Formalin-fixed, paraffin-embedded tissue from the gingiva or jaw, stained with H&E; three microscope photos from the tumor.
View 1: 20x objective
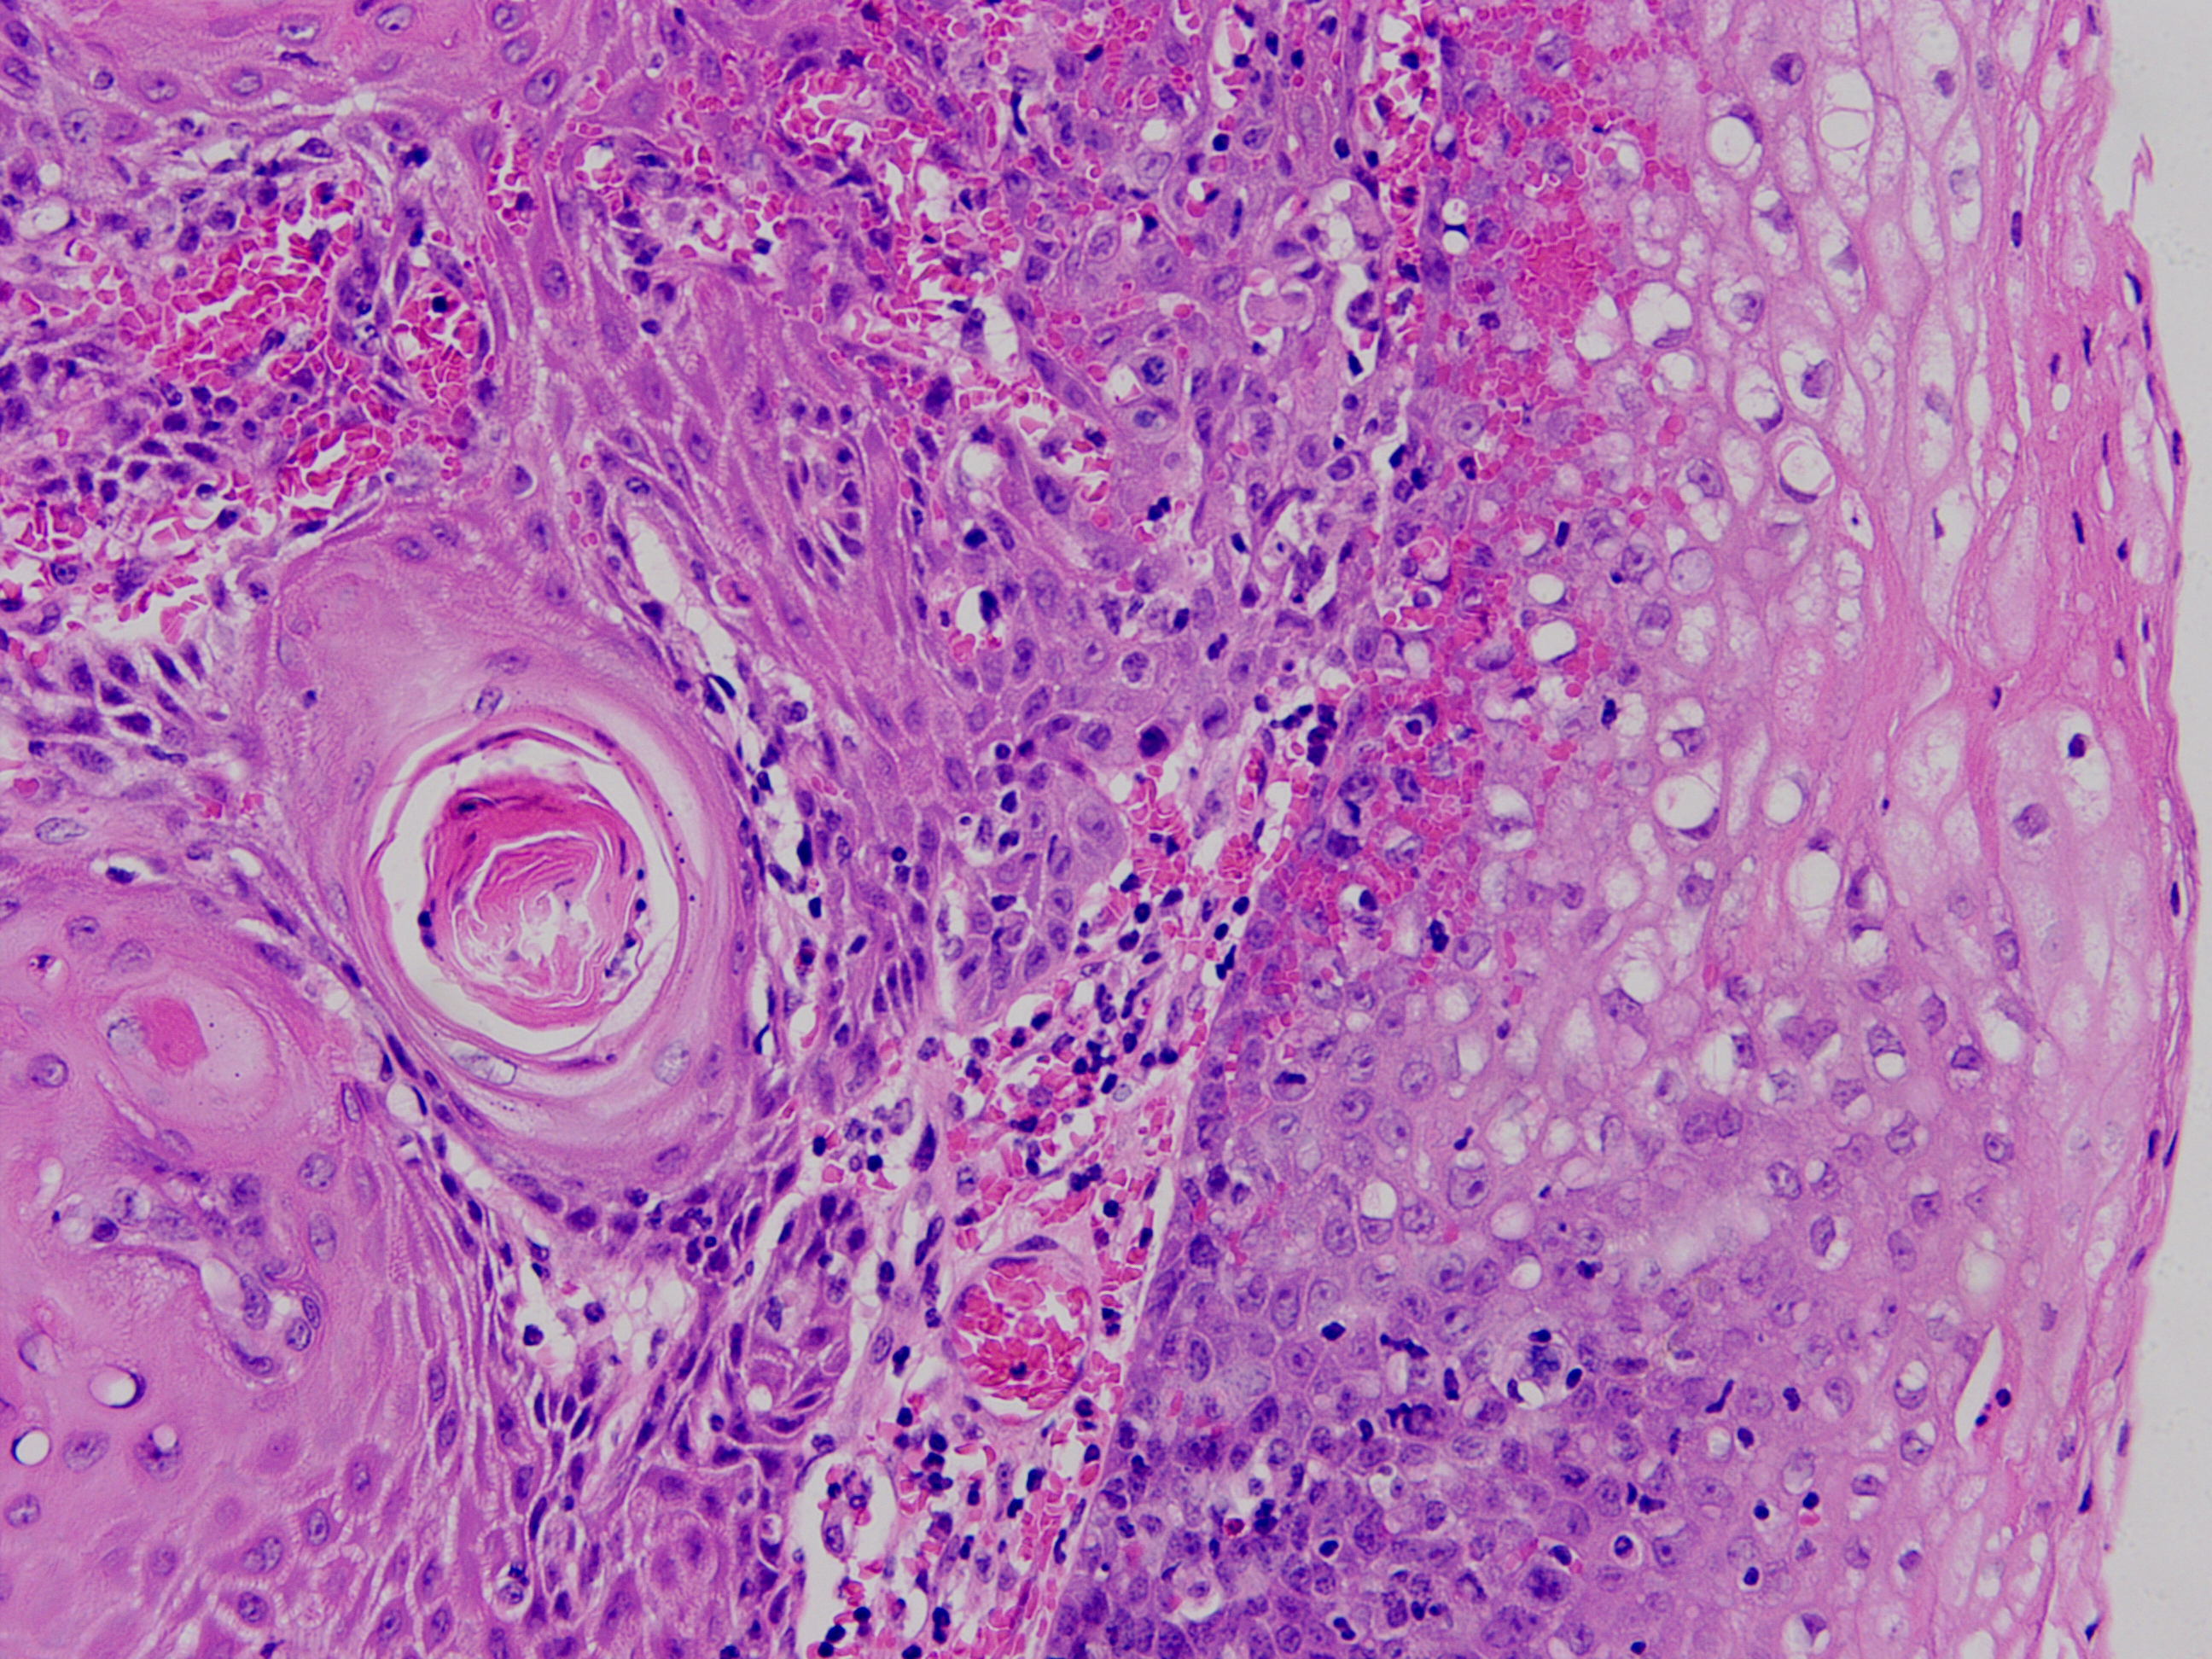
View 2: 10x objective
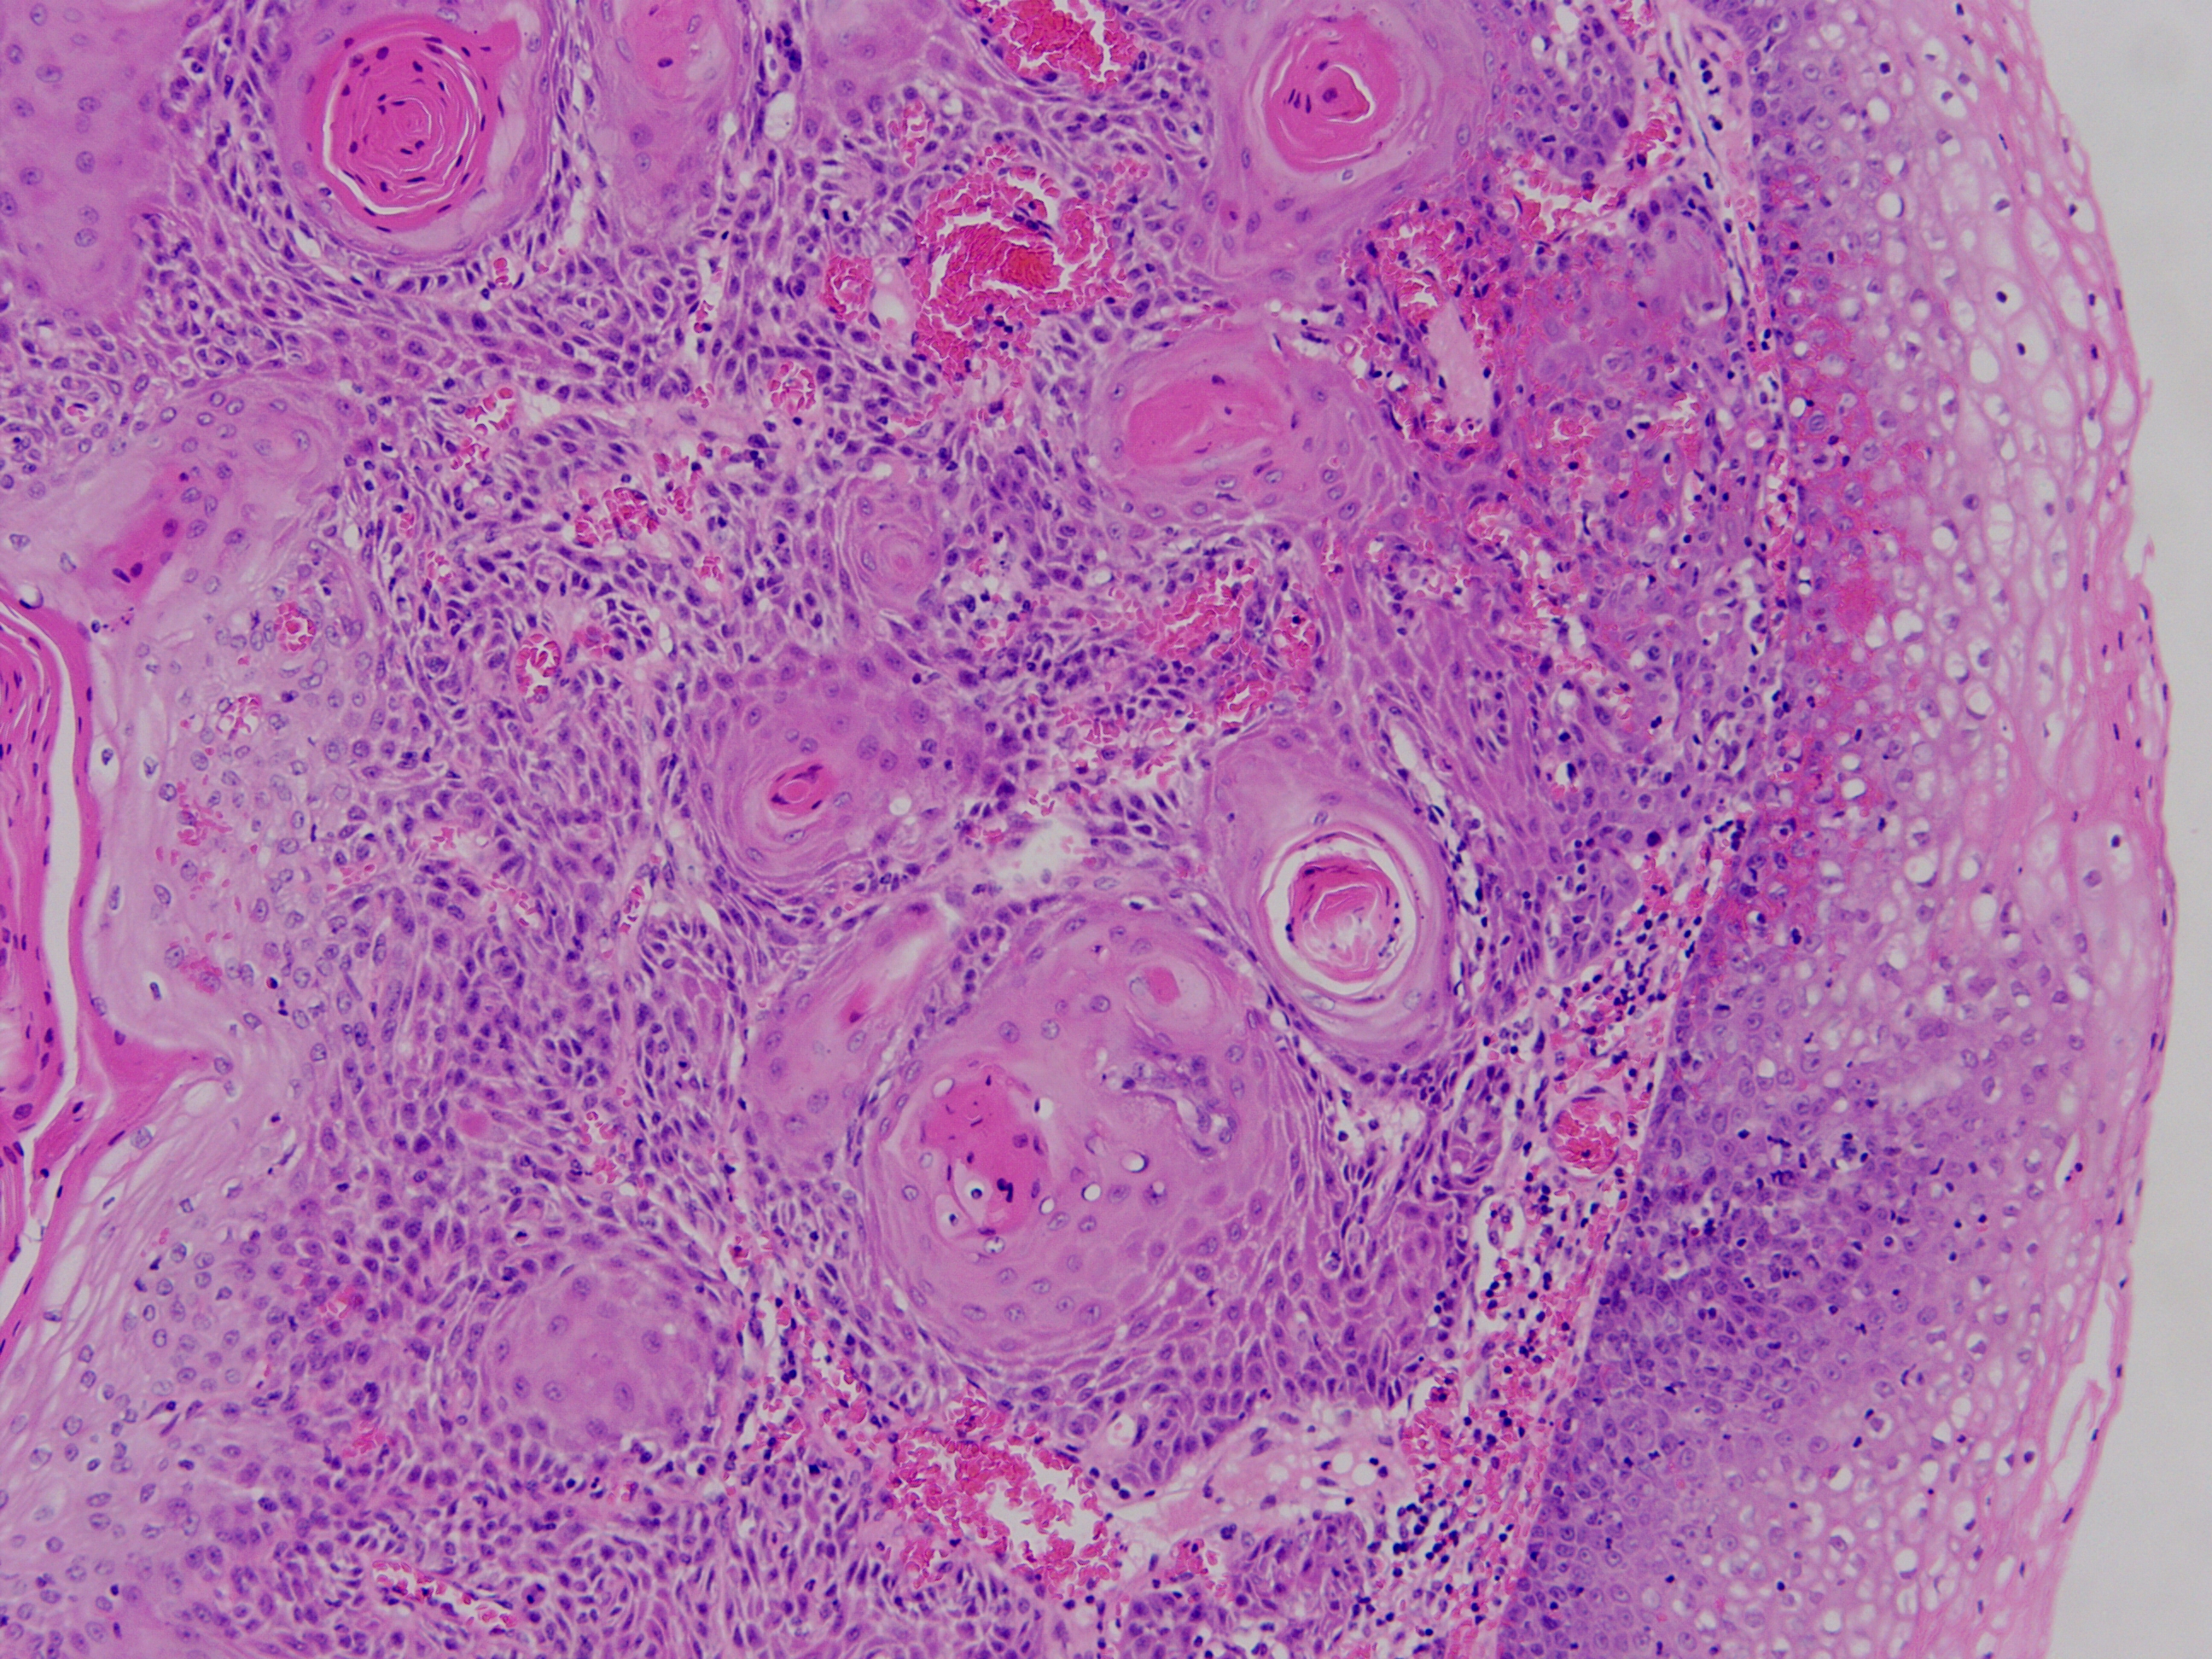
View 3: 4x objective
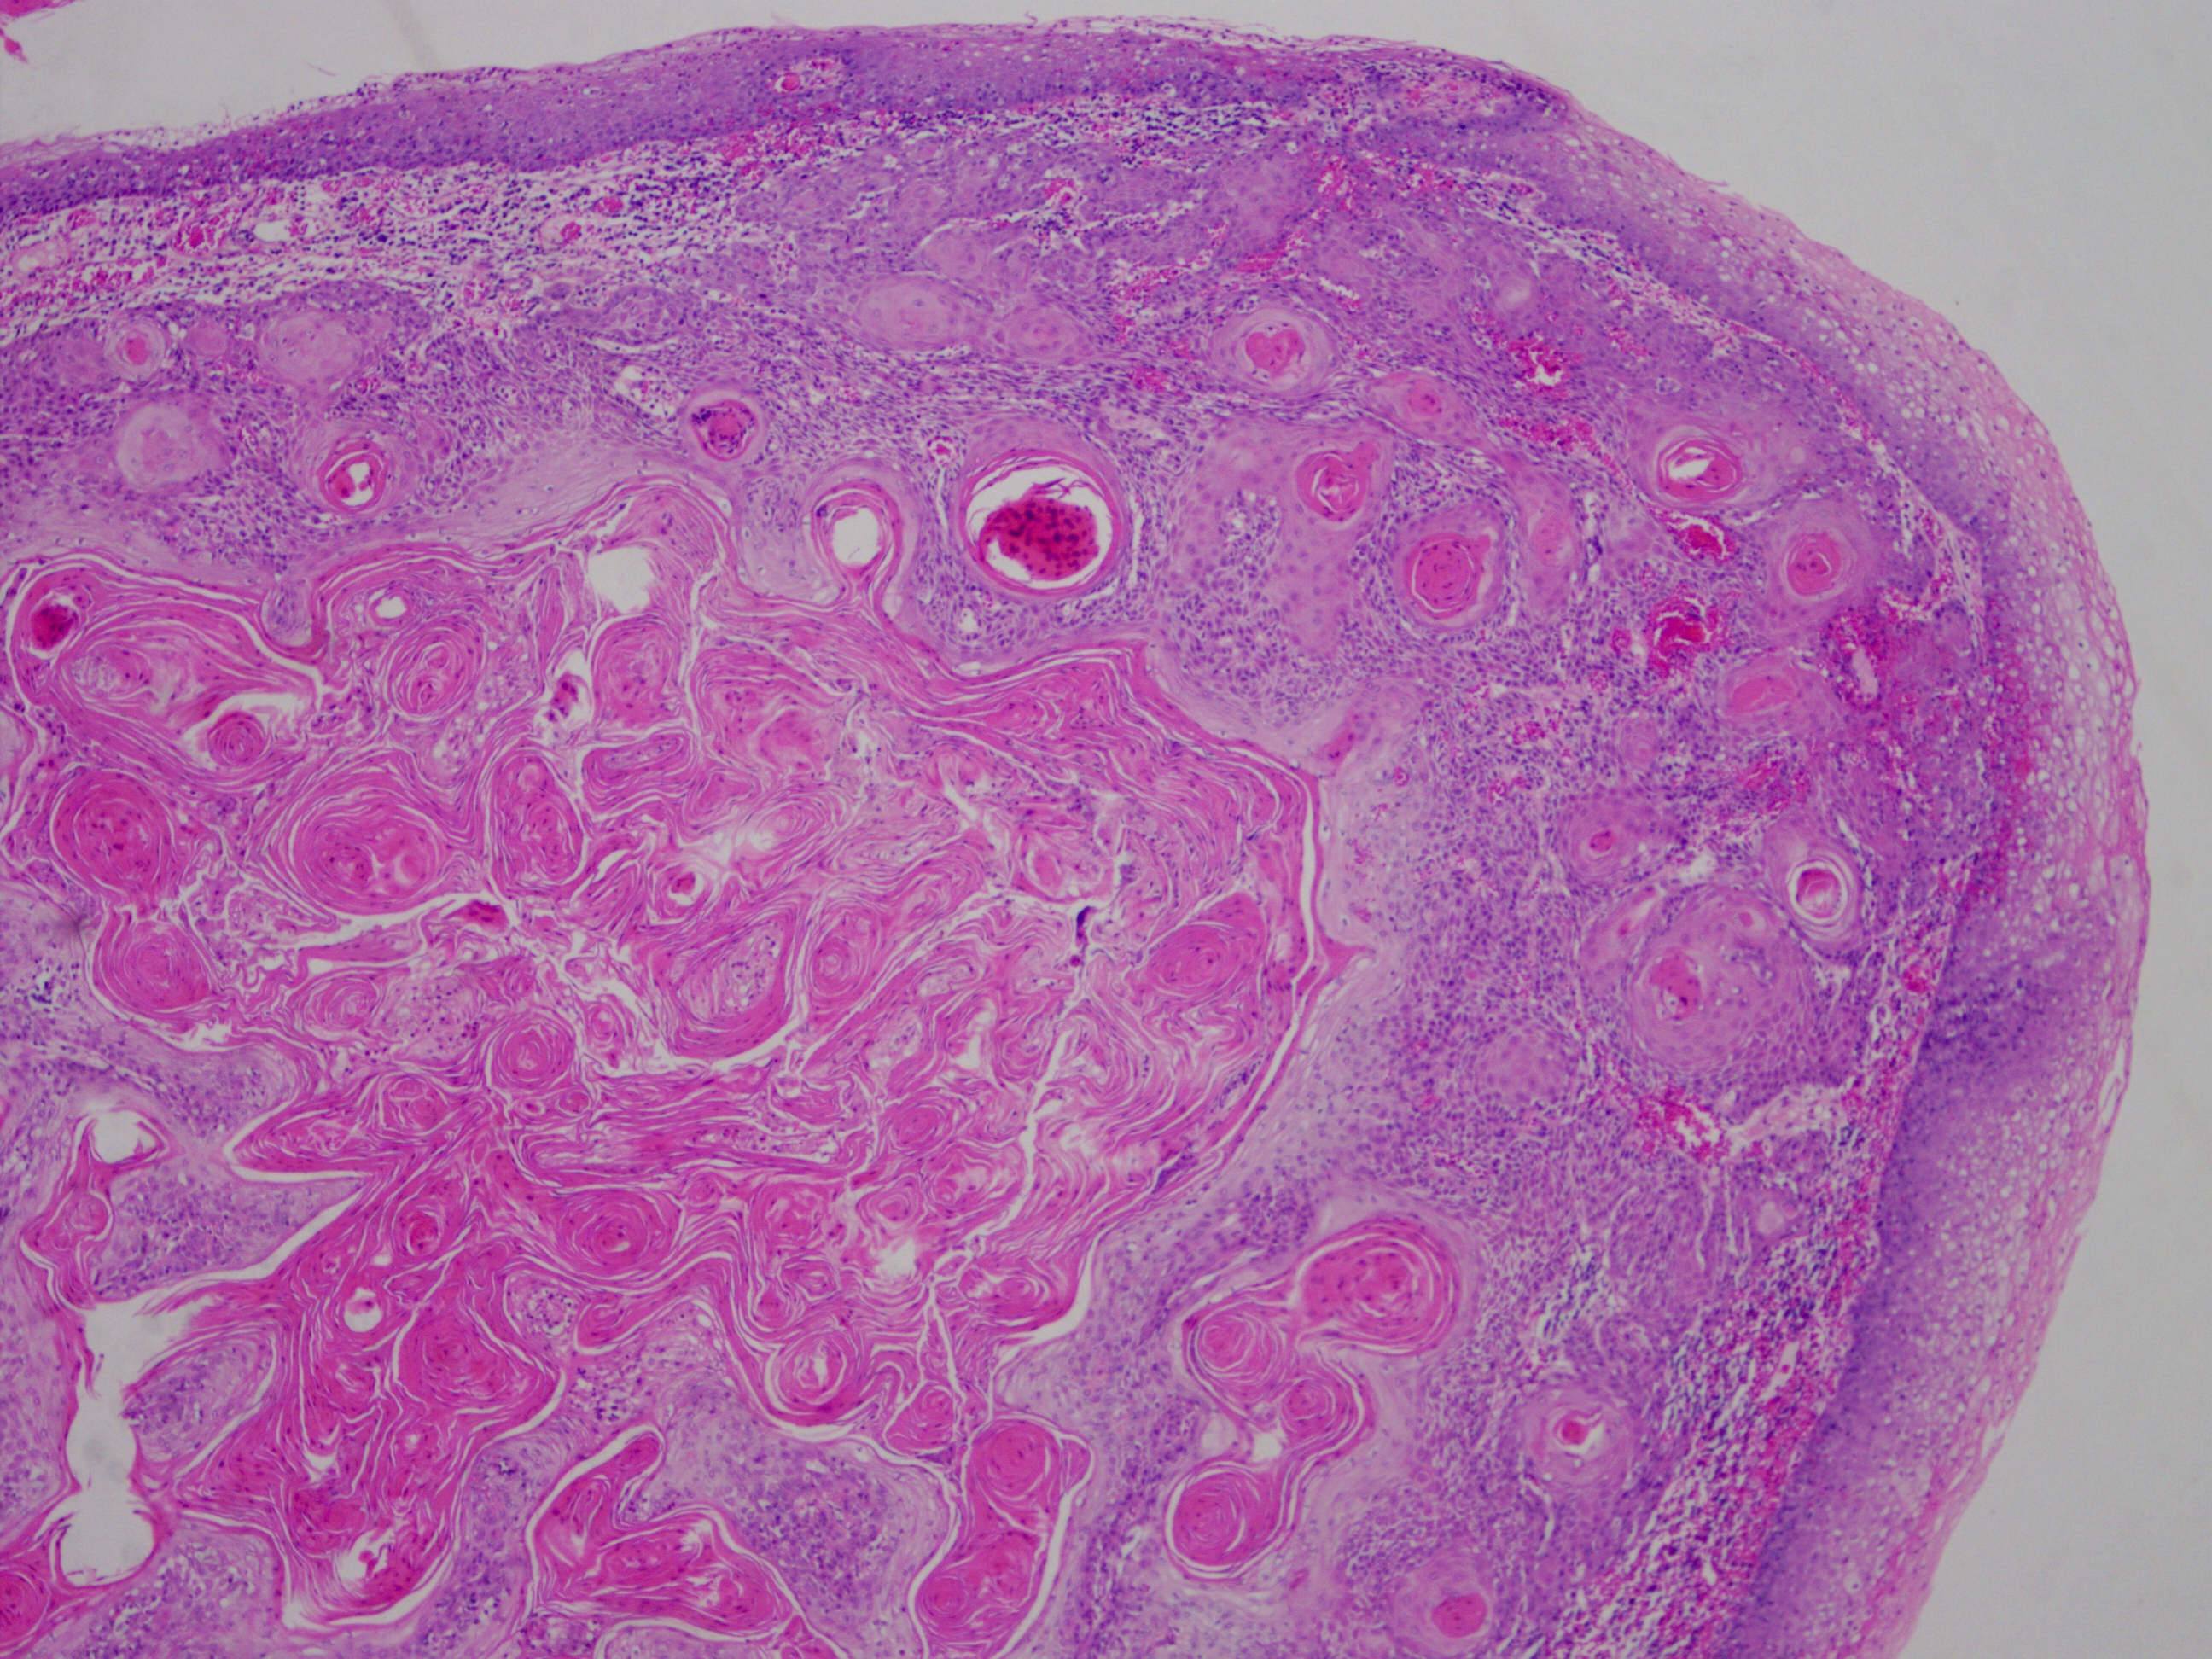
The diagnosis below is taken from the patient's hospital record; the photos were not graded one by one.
The patient's tumor was reported as moderately differentiated oral squamous cell carcinoma.